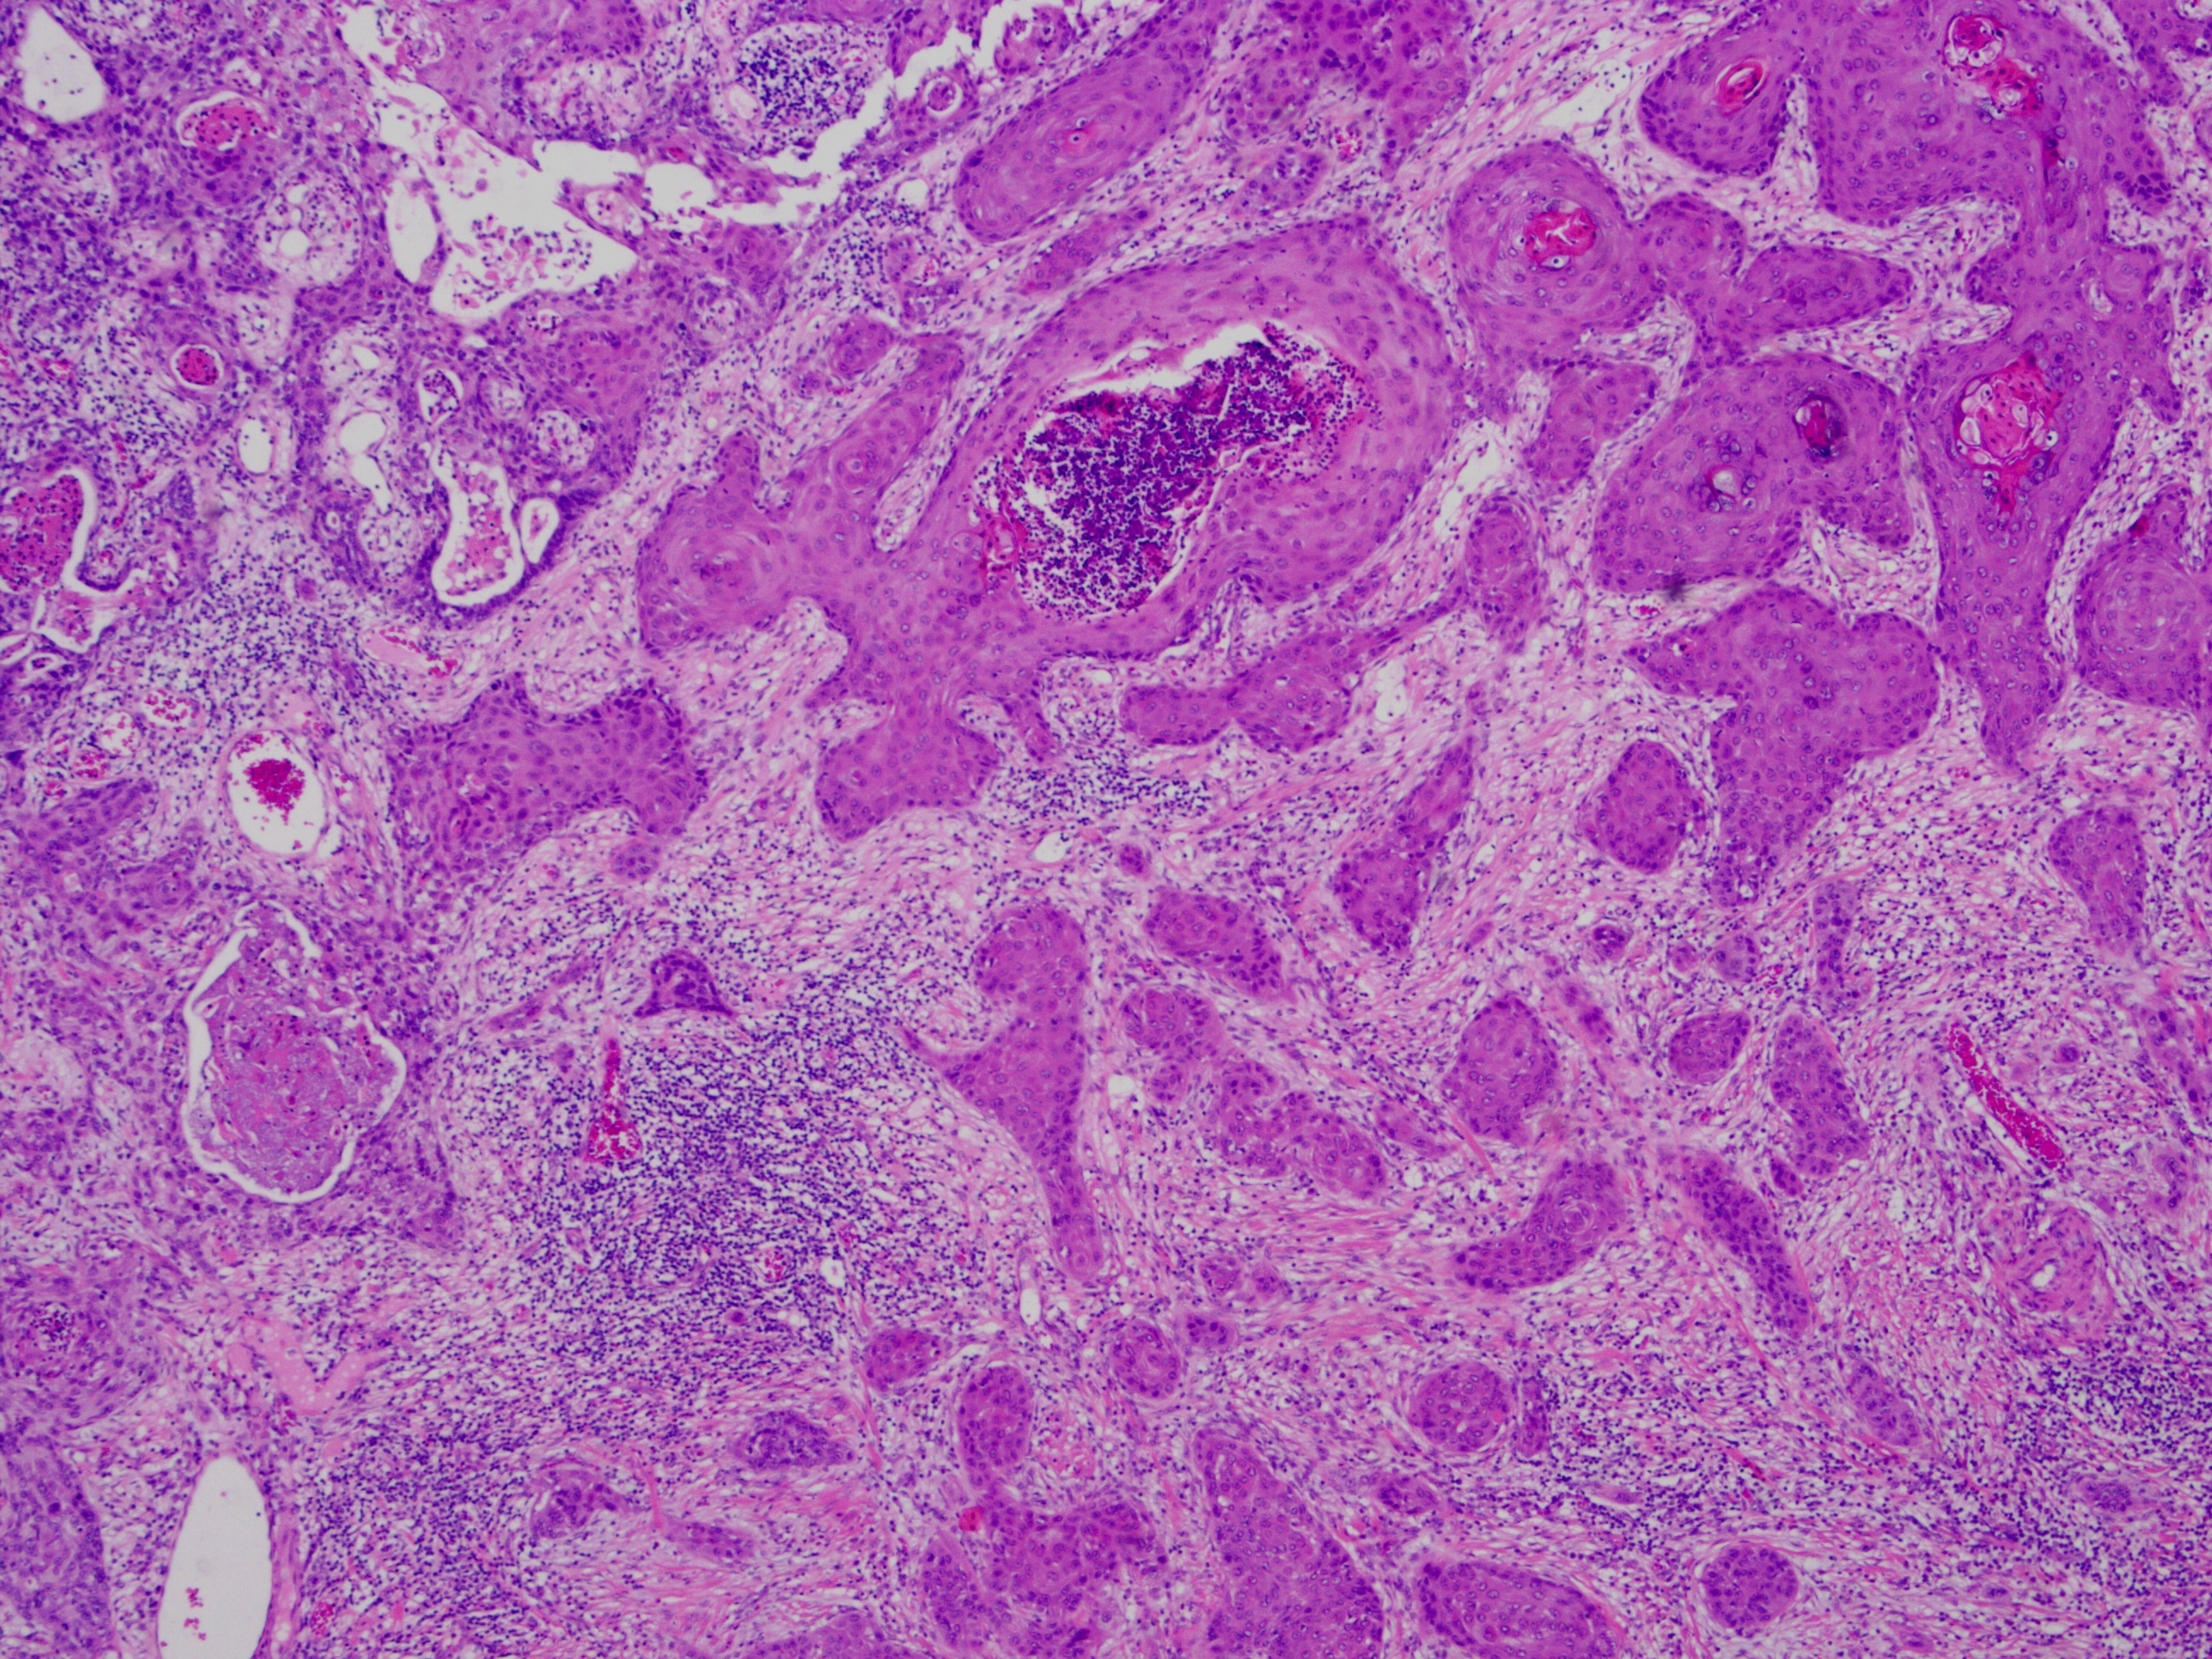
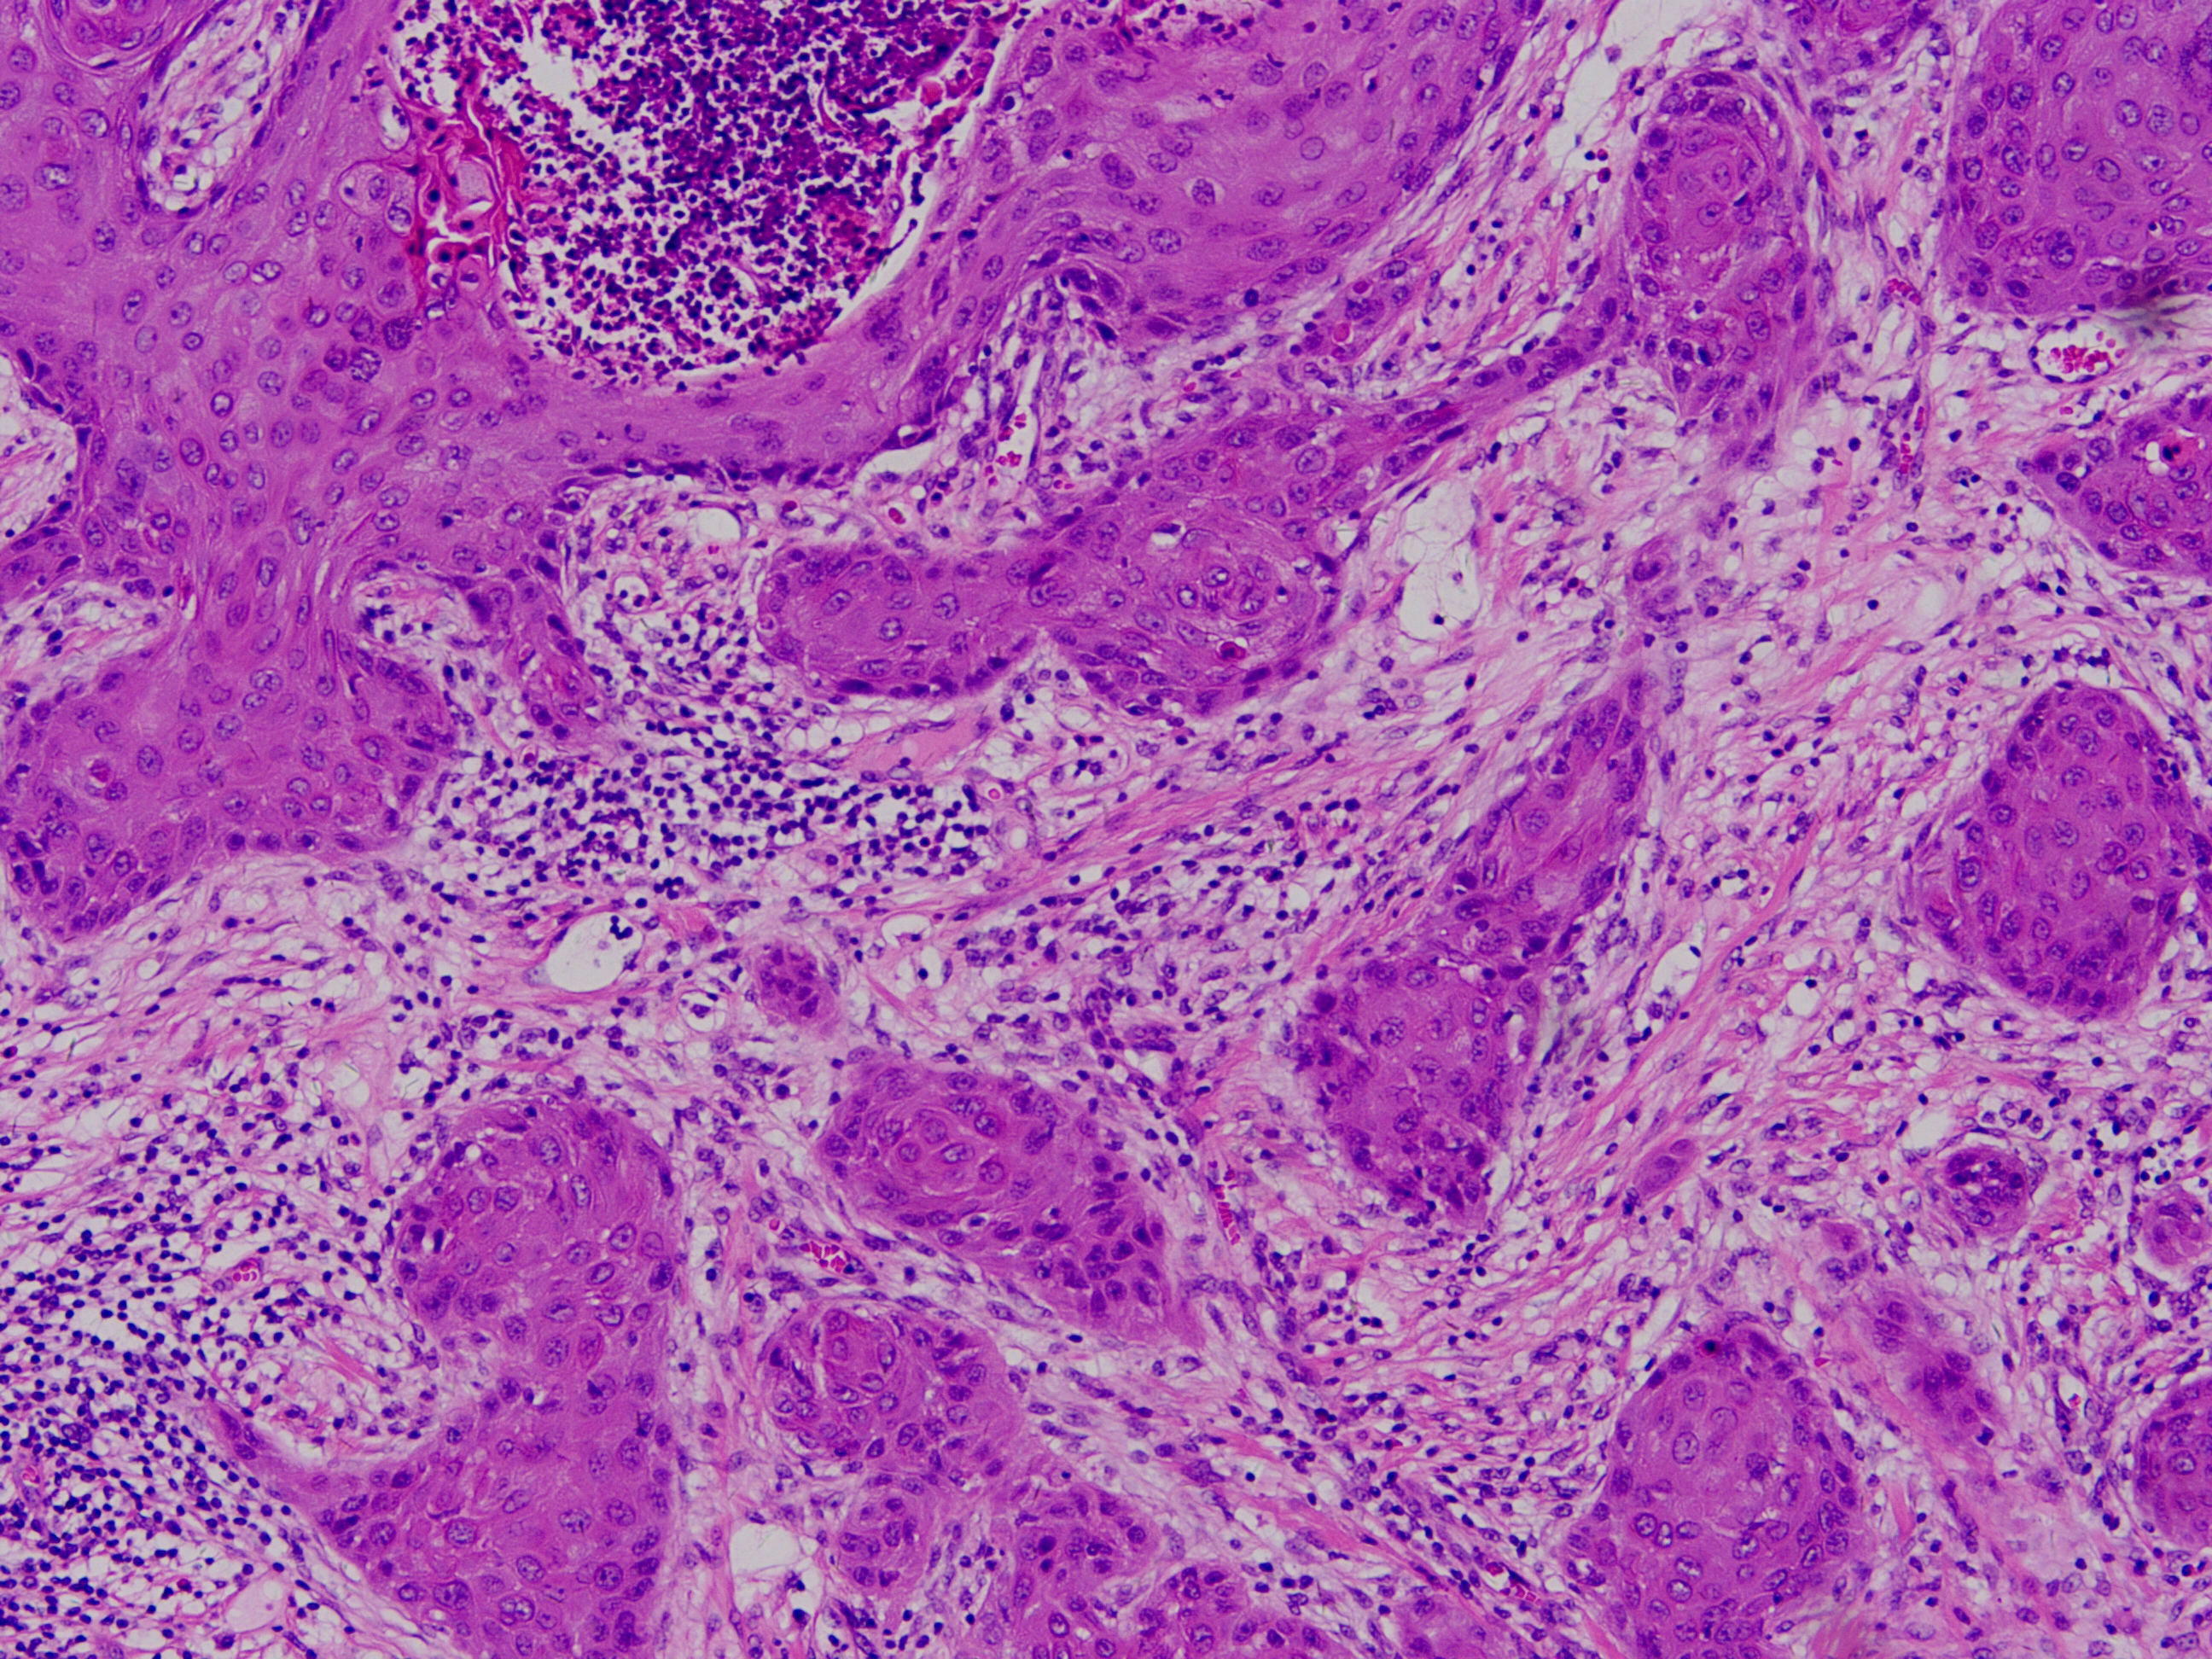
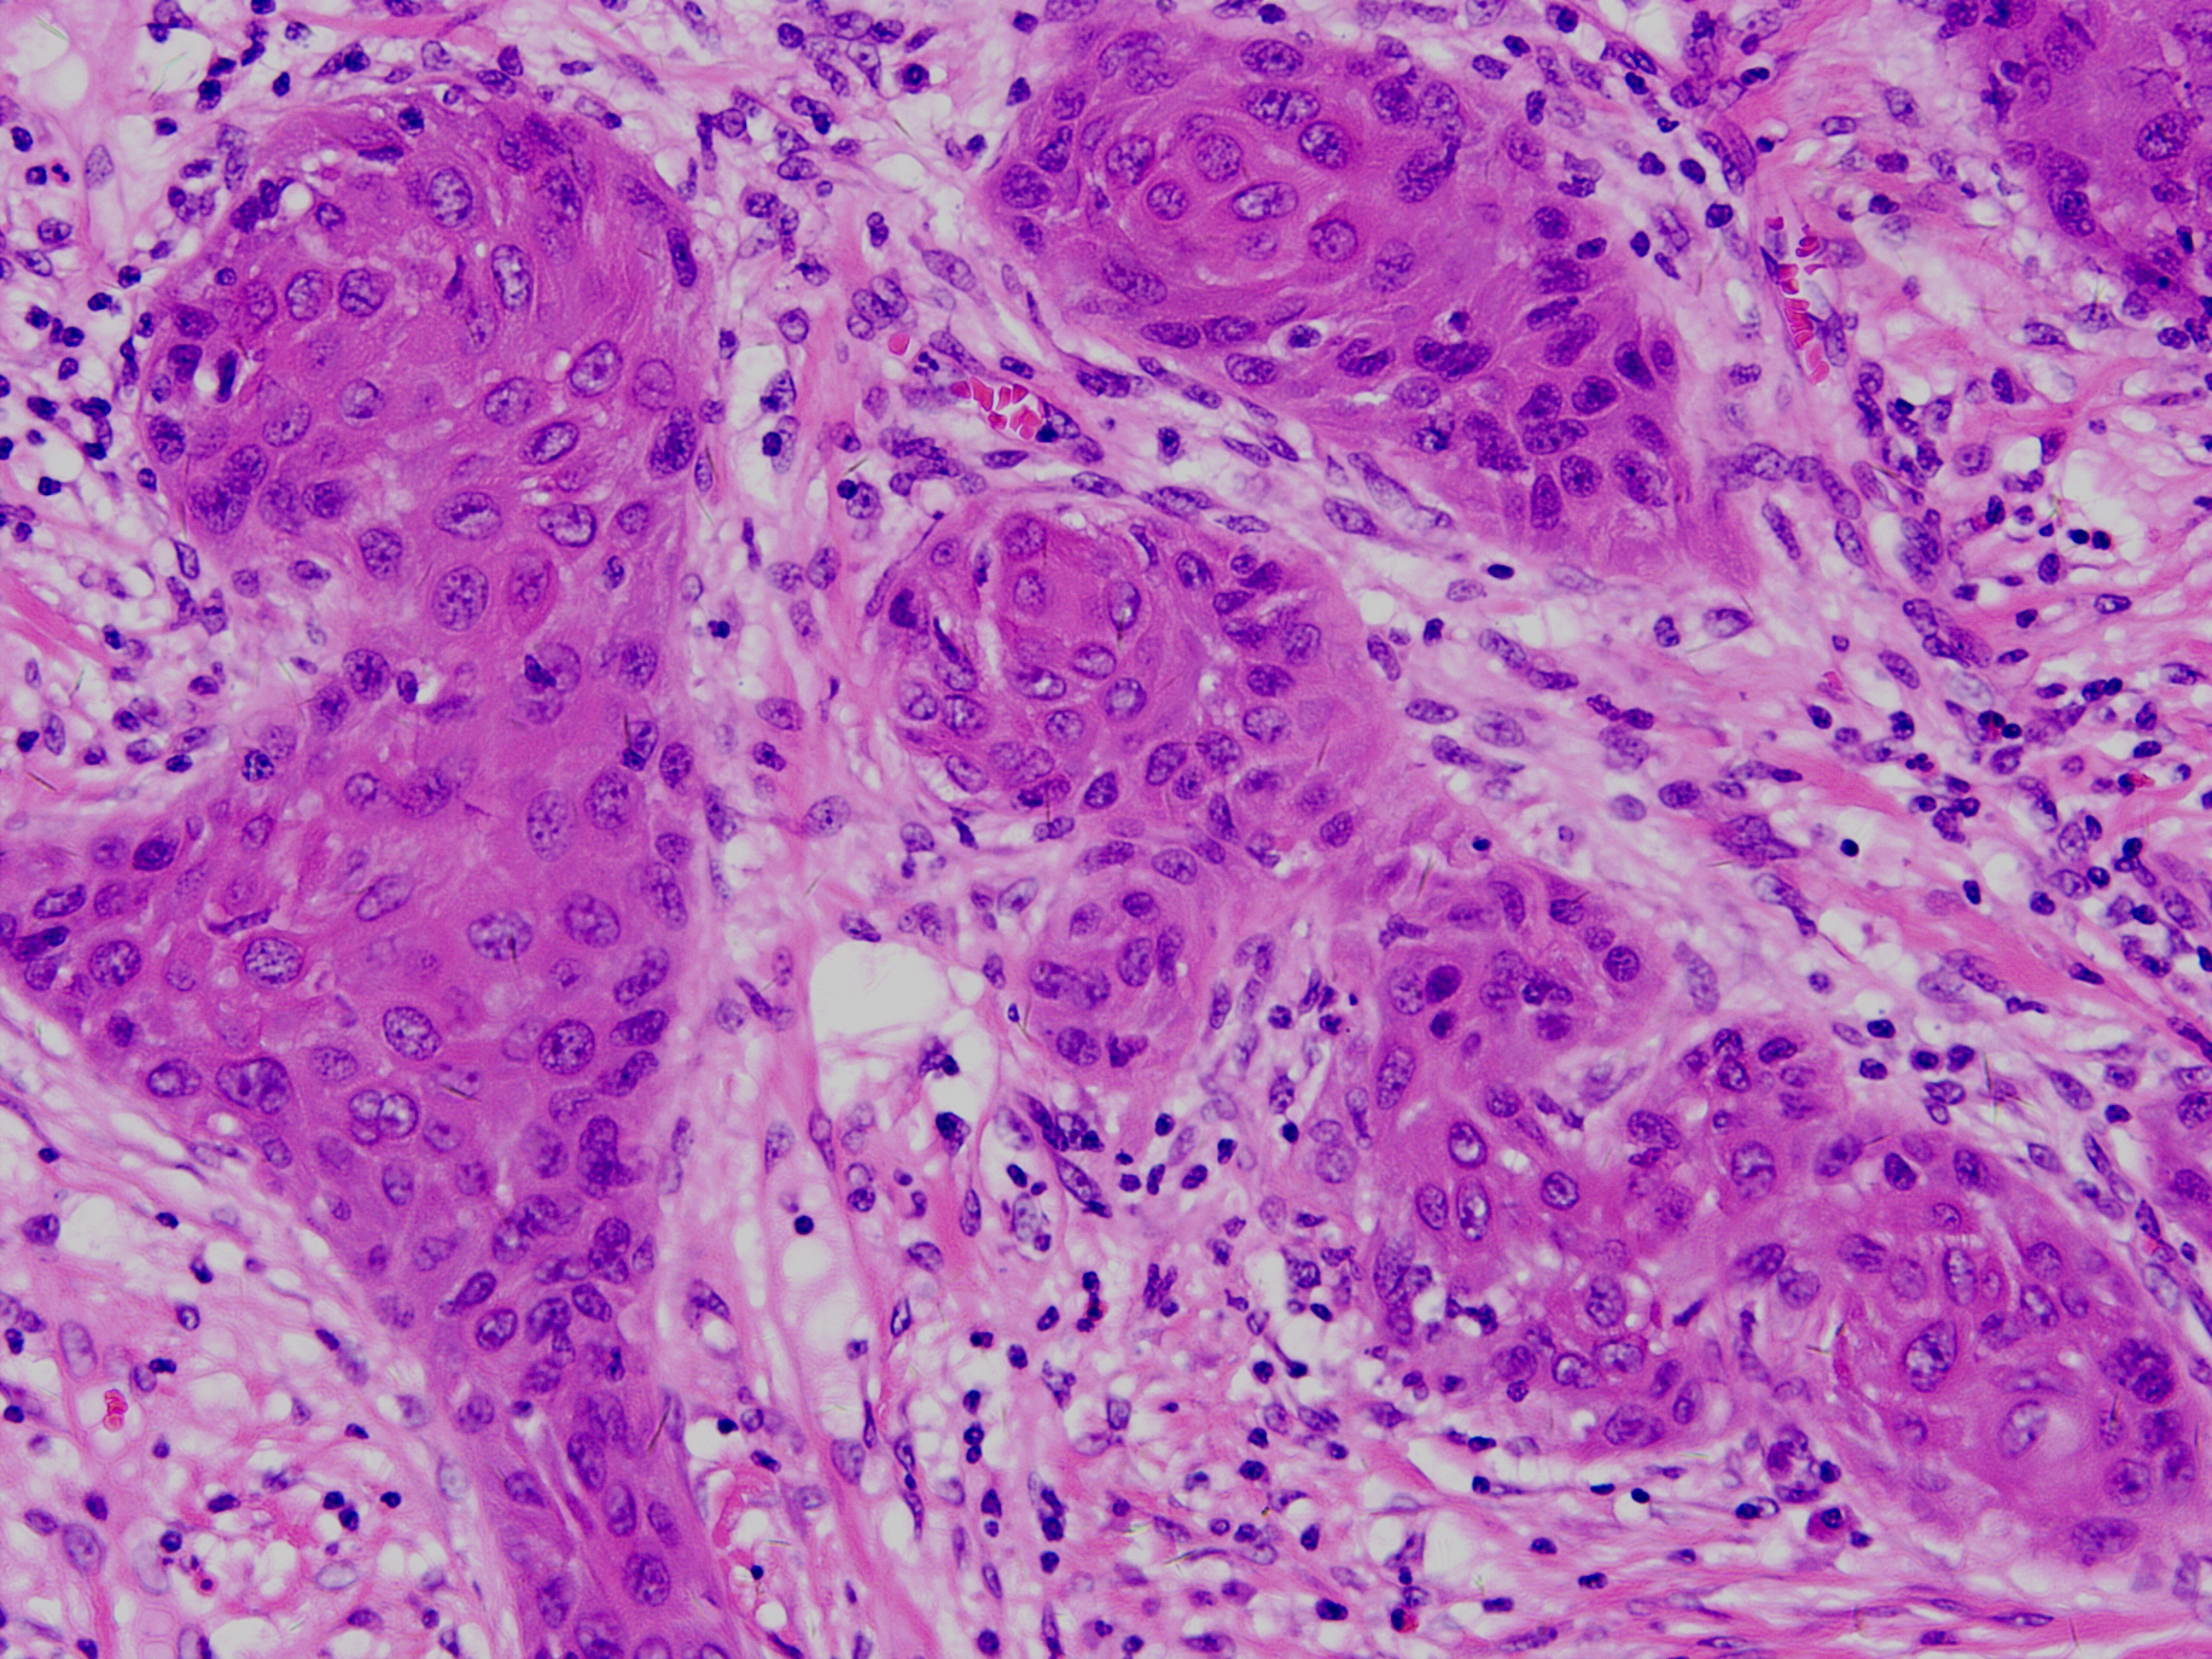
Paraffin section from the inner cheek, H&E: three microscope photos from the tumor core at ×40, ×100 and ×200, in that order.
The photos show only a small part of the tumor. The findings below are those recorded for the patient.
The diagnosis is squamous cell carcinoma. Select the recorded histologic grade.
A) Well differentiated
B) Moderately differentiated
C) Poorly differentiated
Answer: B) Moderately differentiated.
The record notes metastasis to head and neck lymph nodes. No evidence of intravascular tumor emboli or perineural invasion is recorded. The record gives the resection margin as negative.